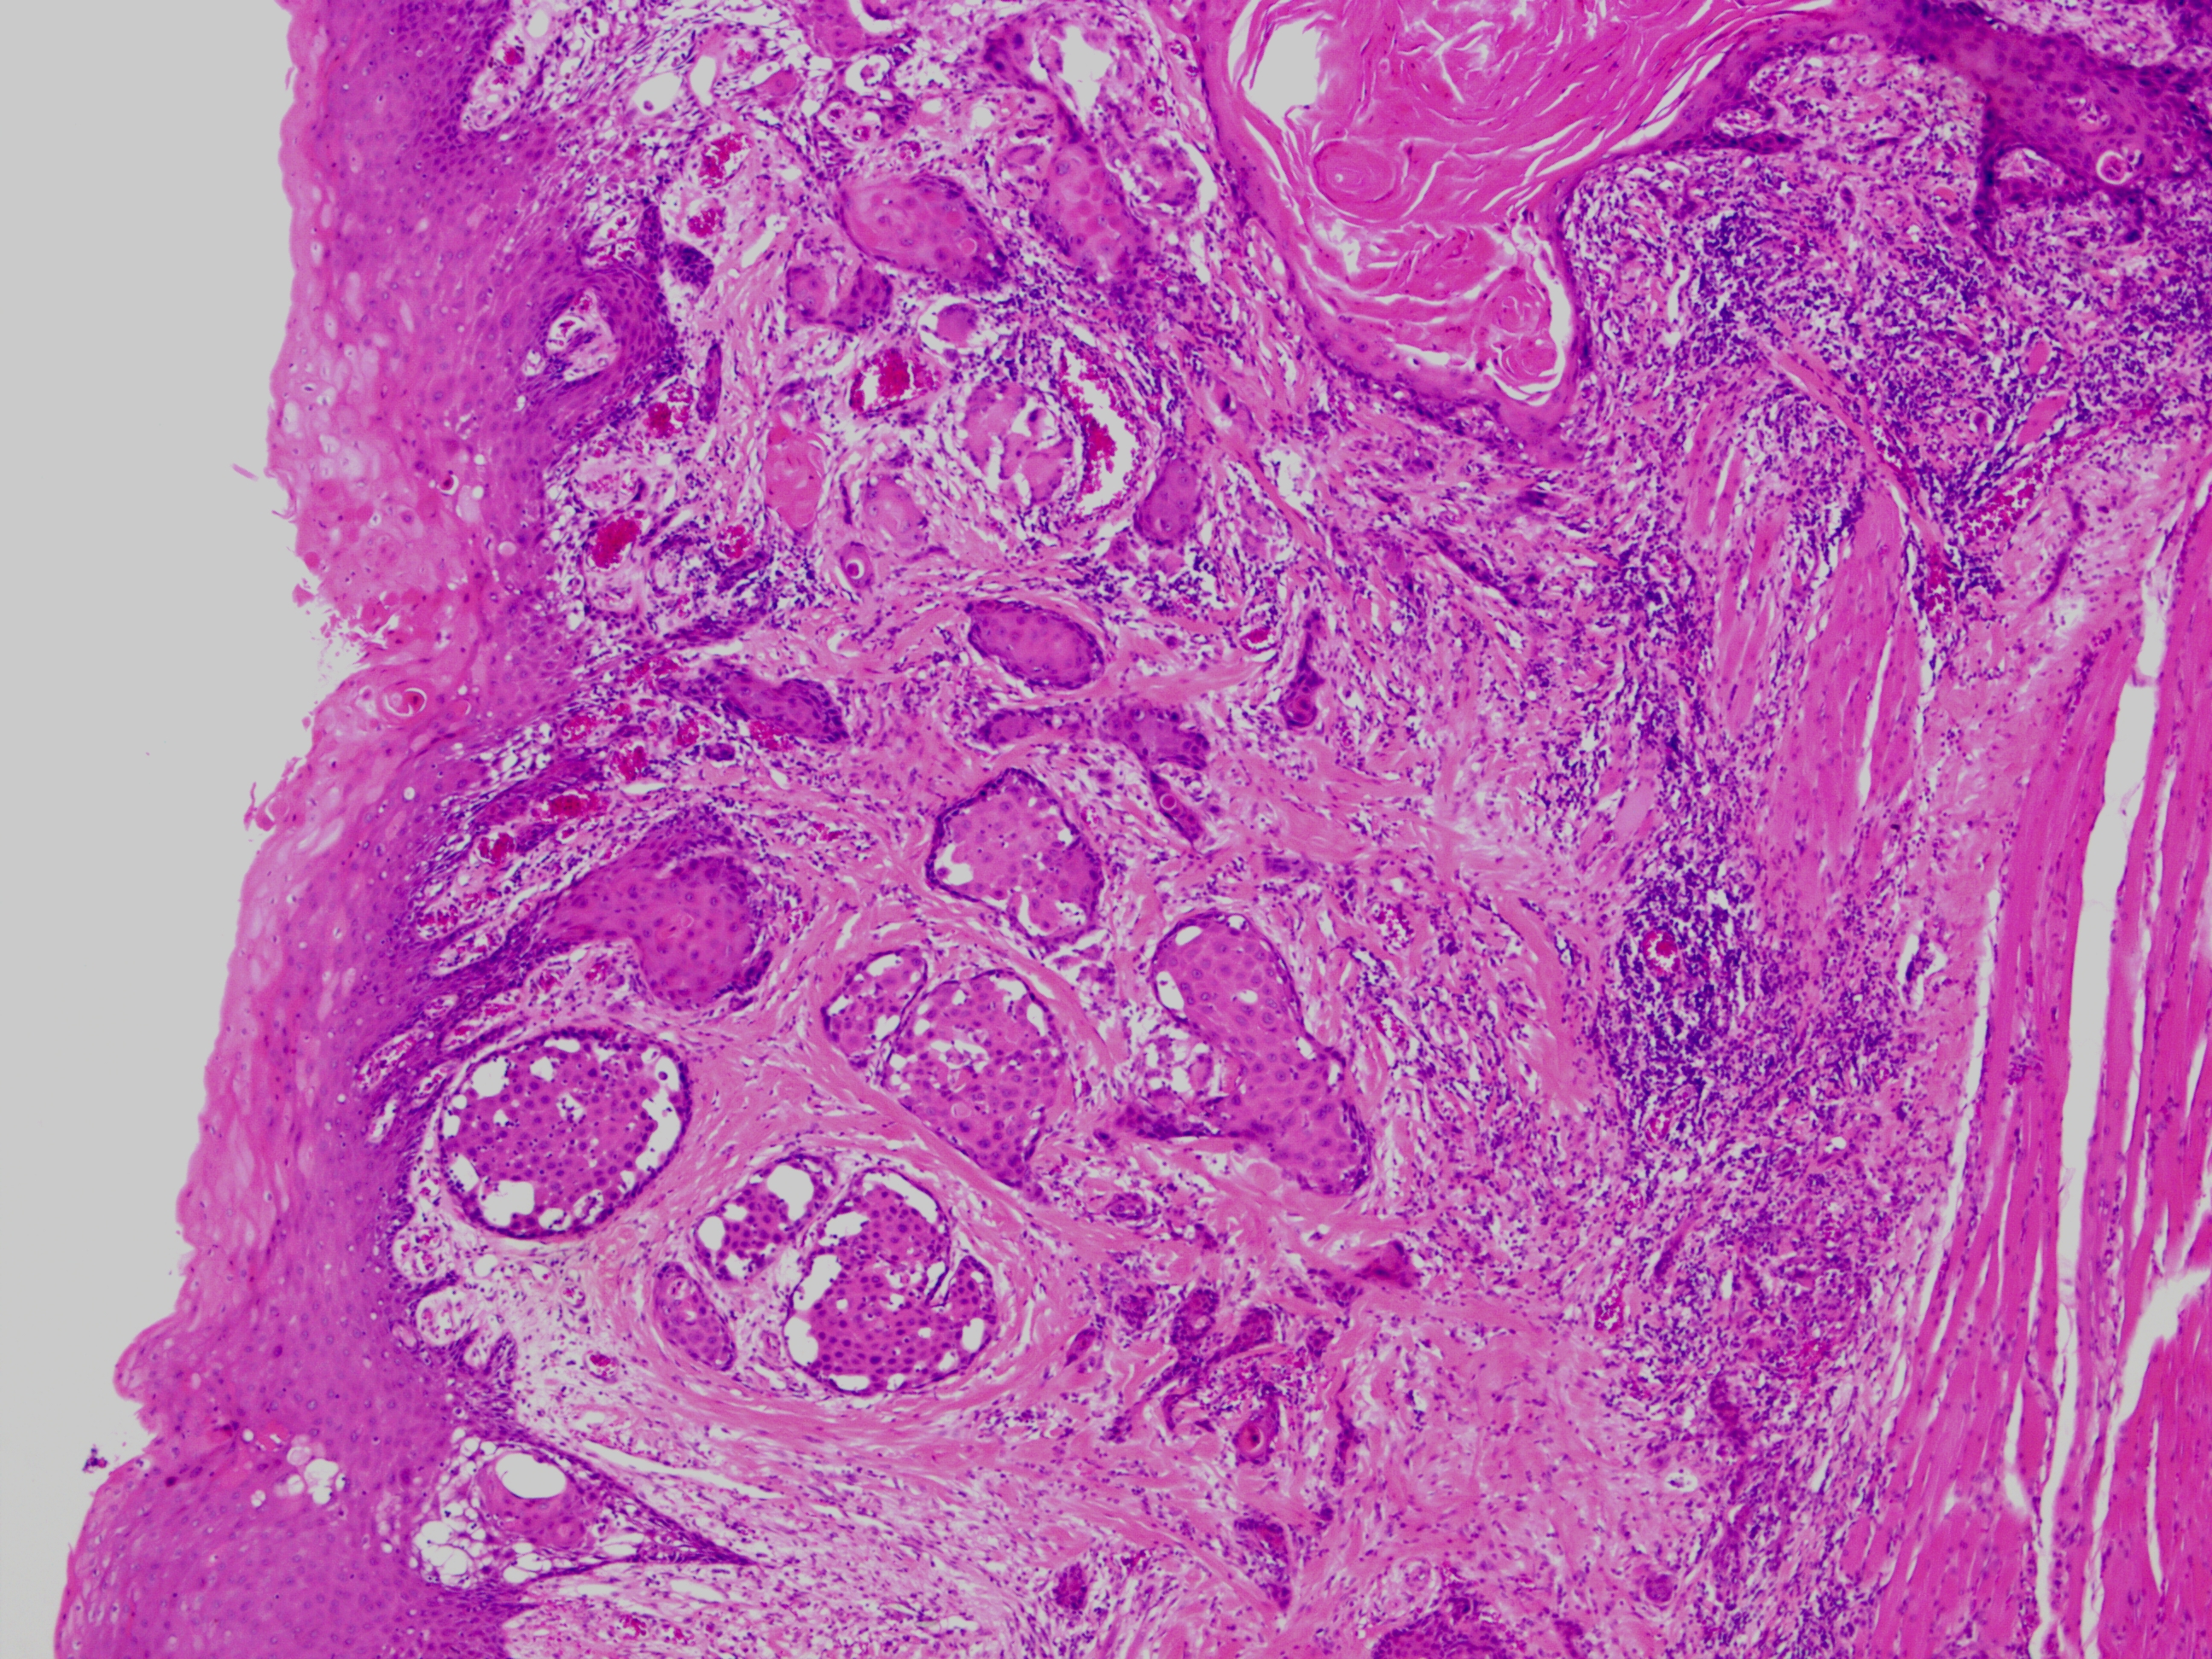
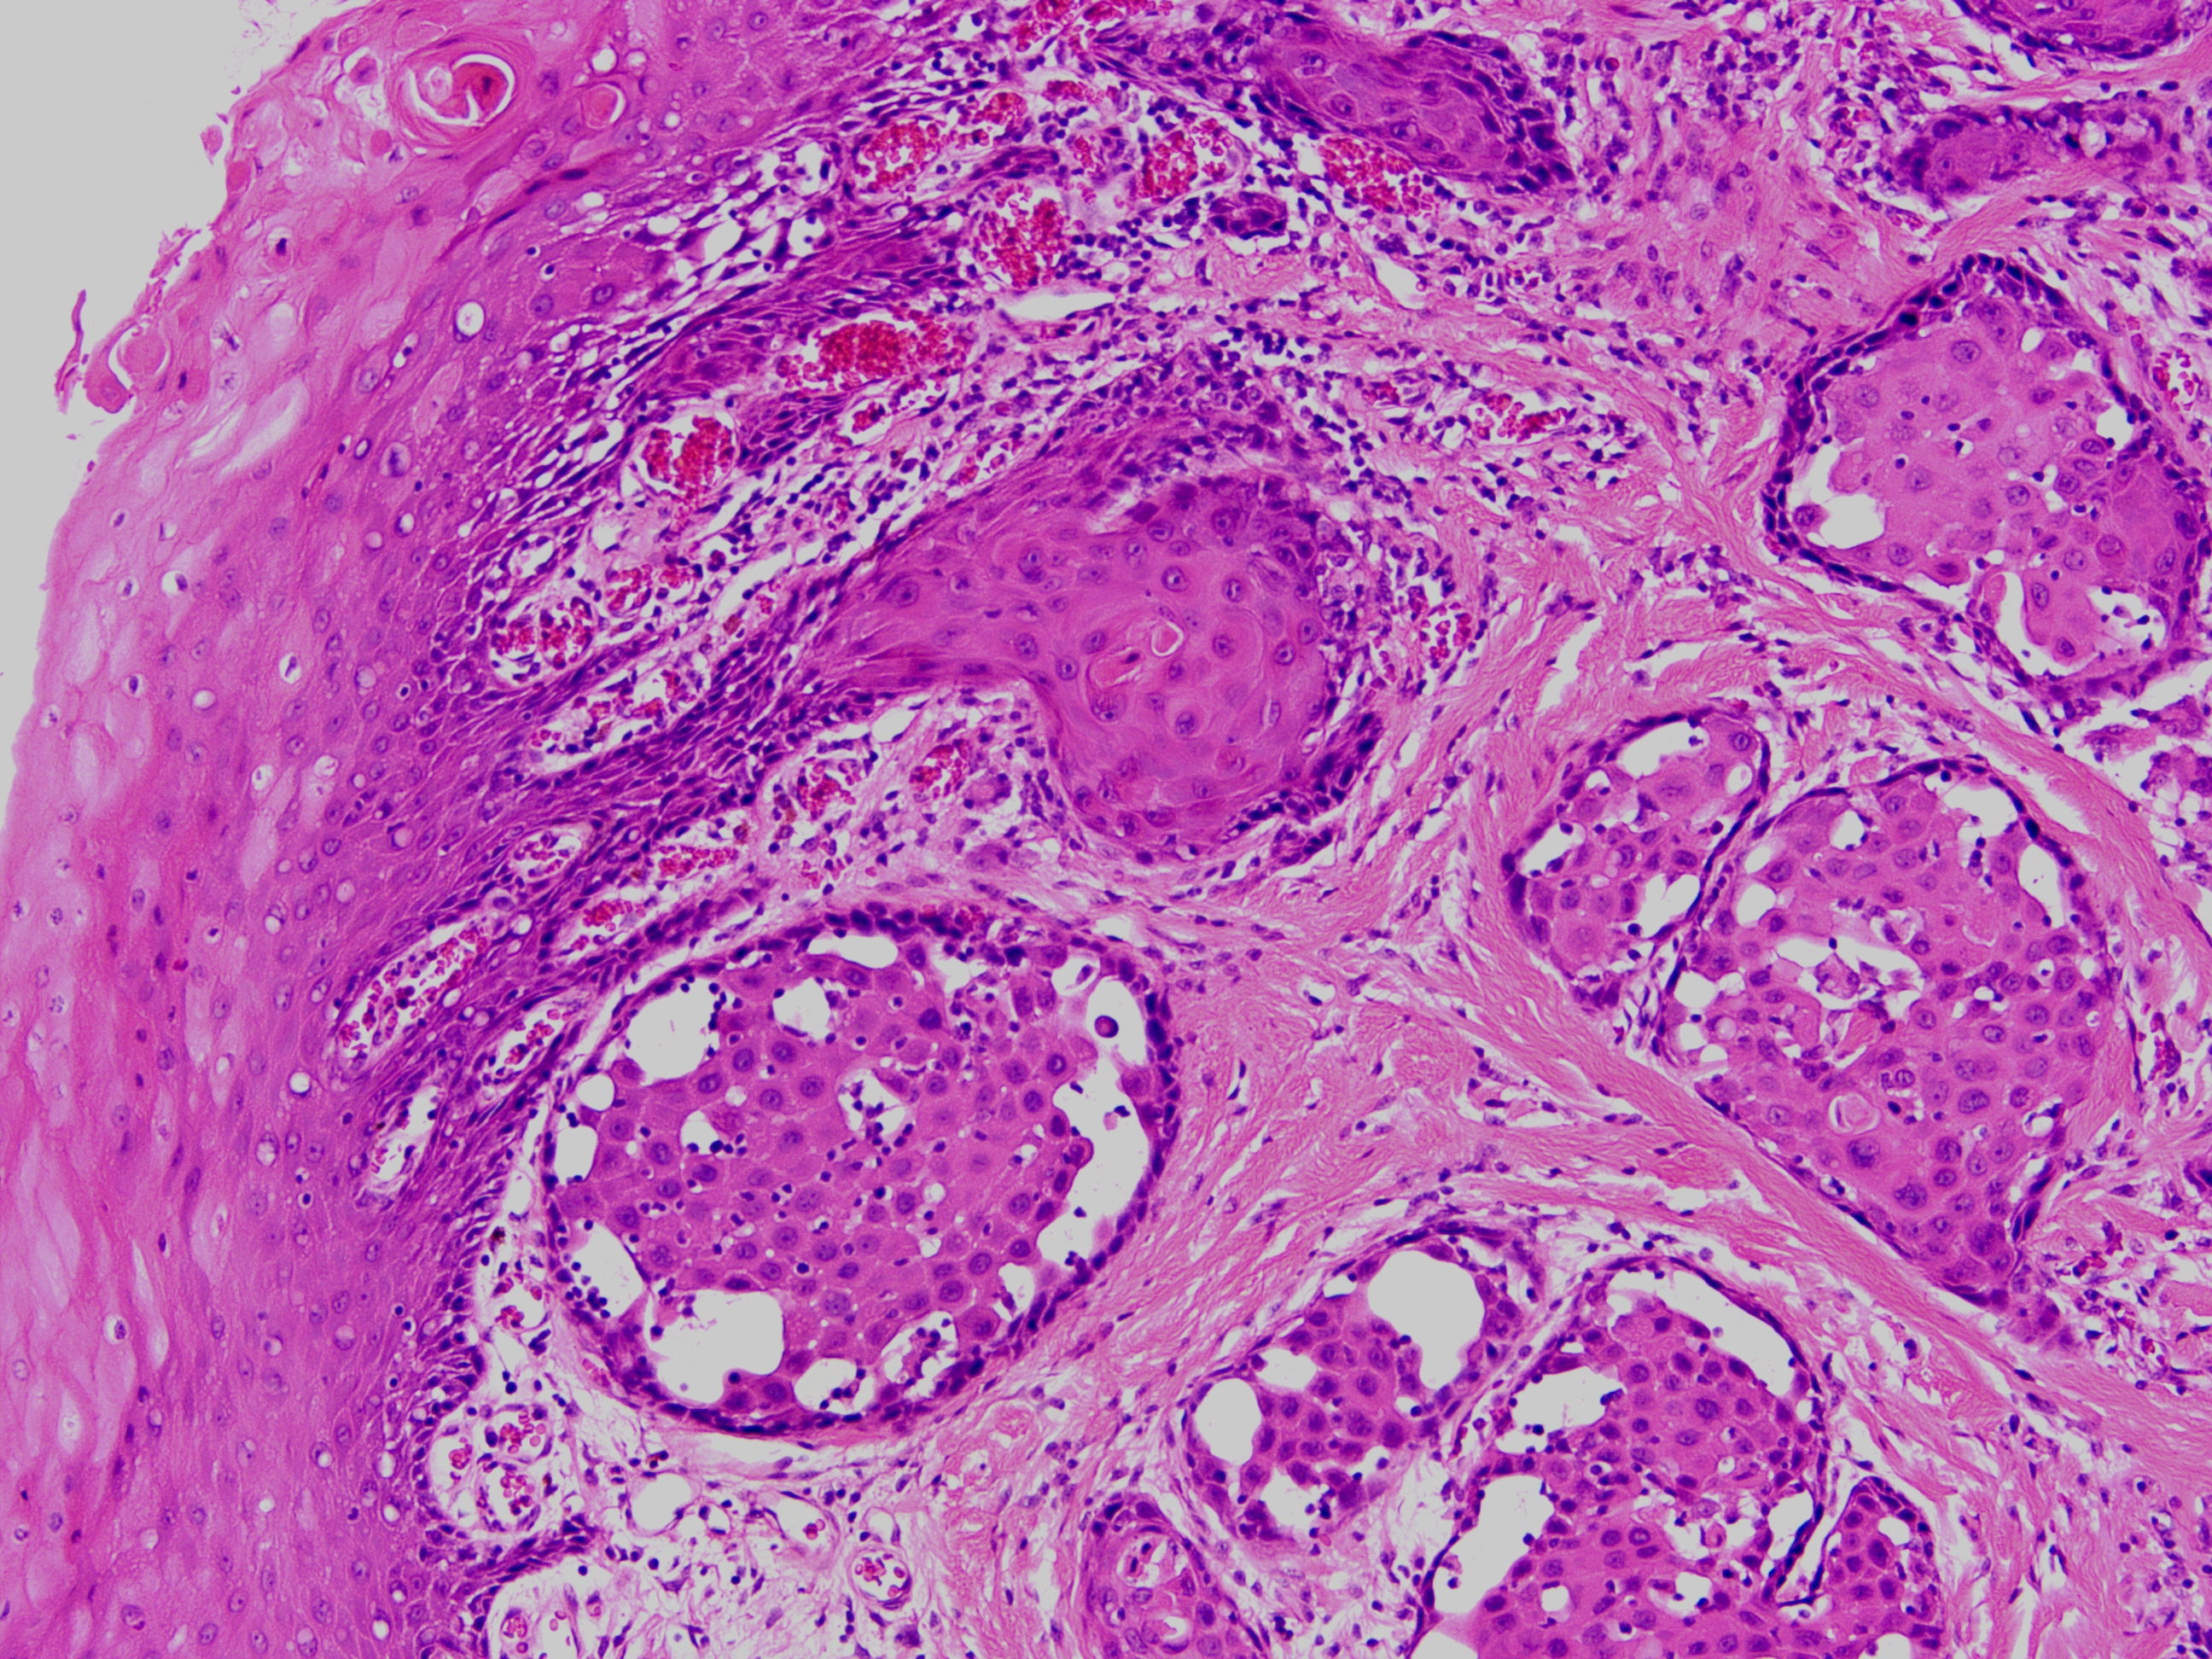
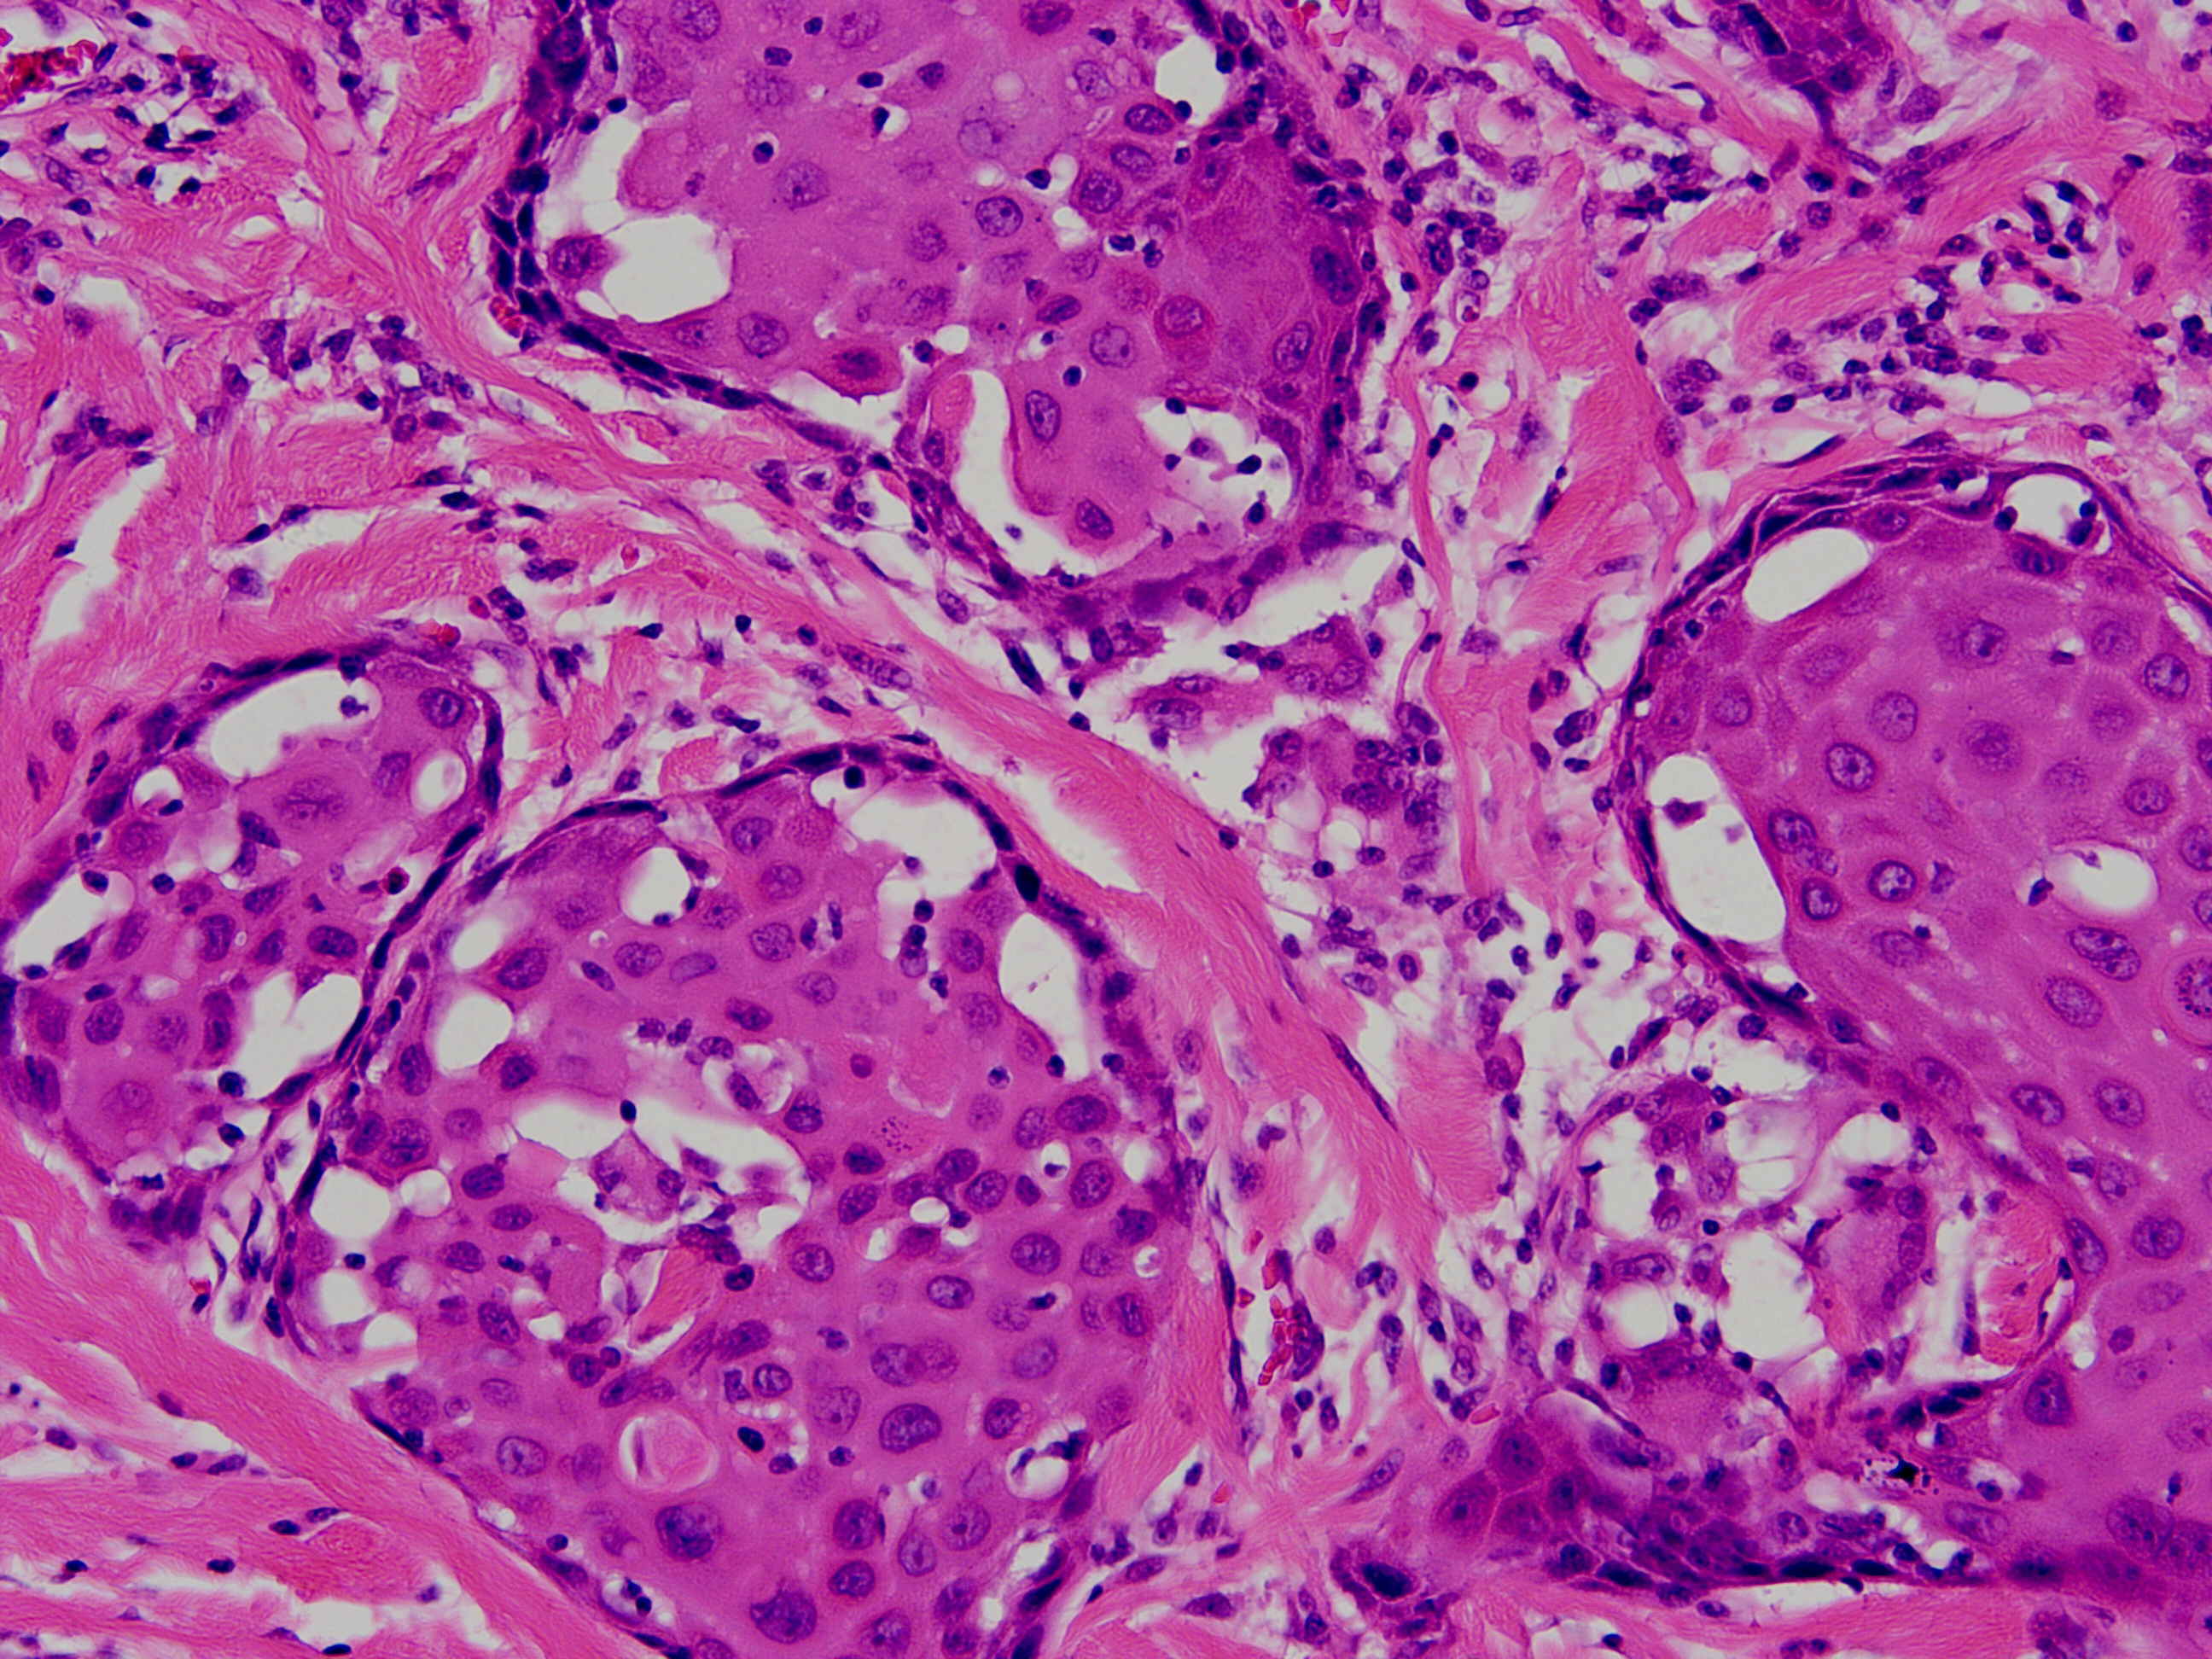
Three views of one area at ×40, ×100 and ×200, in that order: a lesion removed from the gingiva or jaw, stained with H&E, showing the lesion.
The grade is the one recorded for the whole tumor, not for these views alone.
Diagnosis: oral squamous cell carcinoma
Differentiation: moderately differentiated